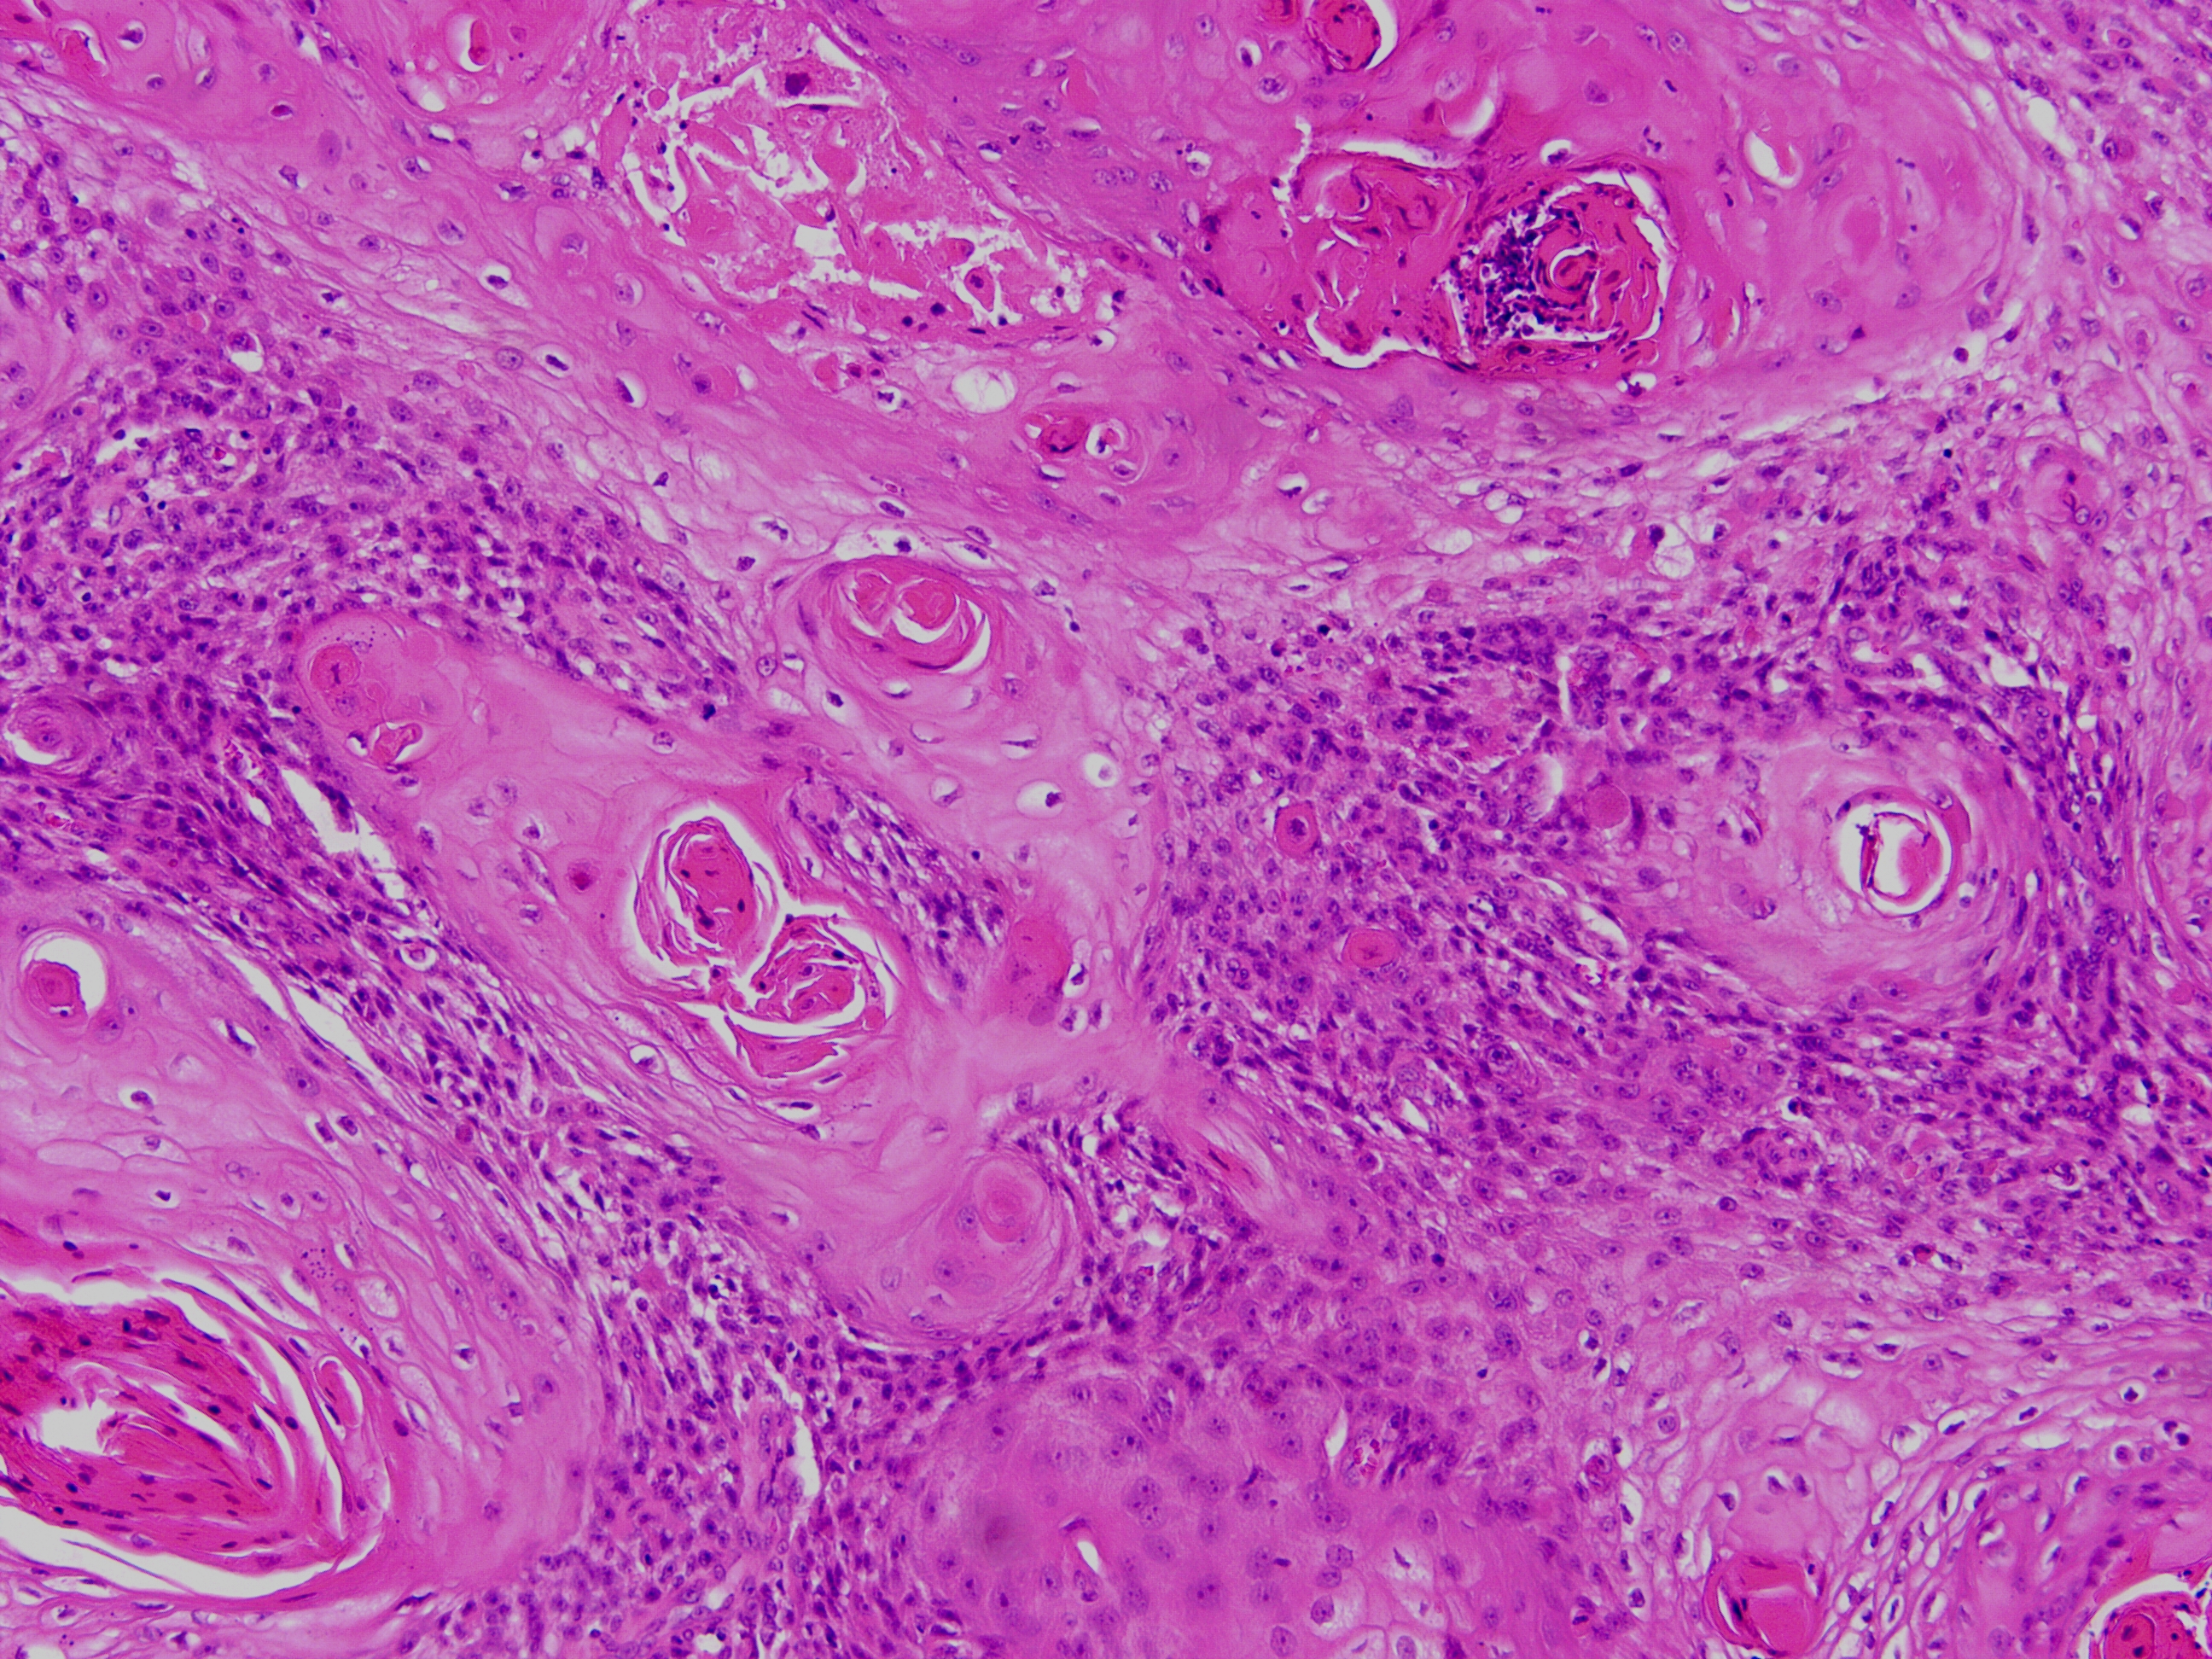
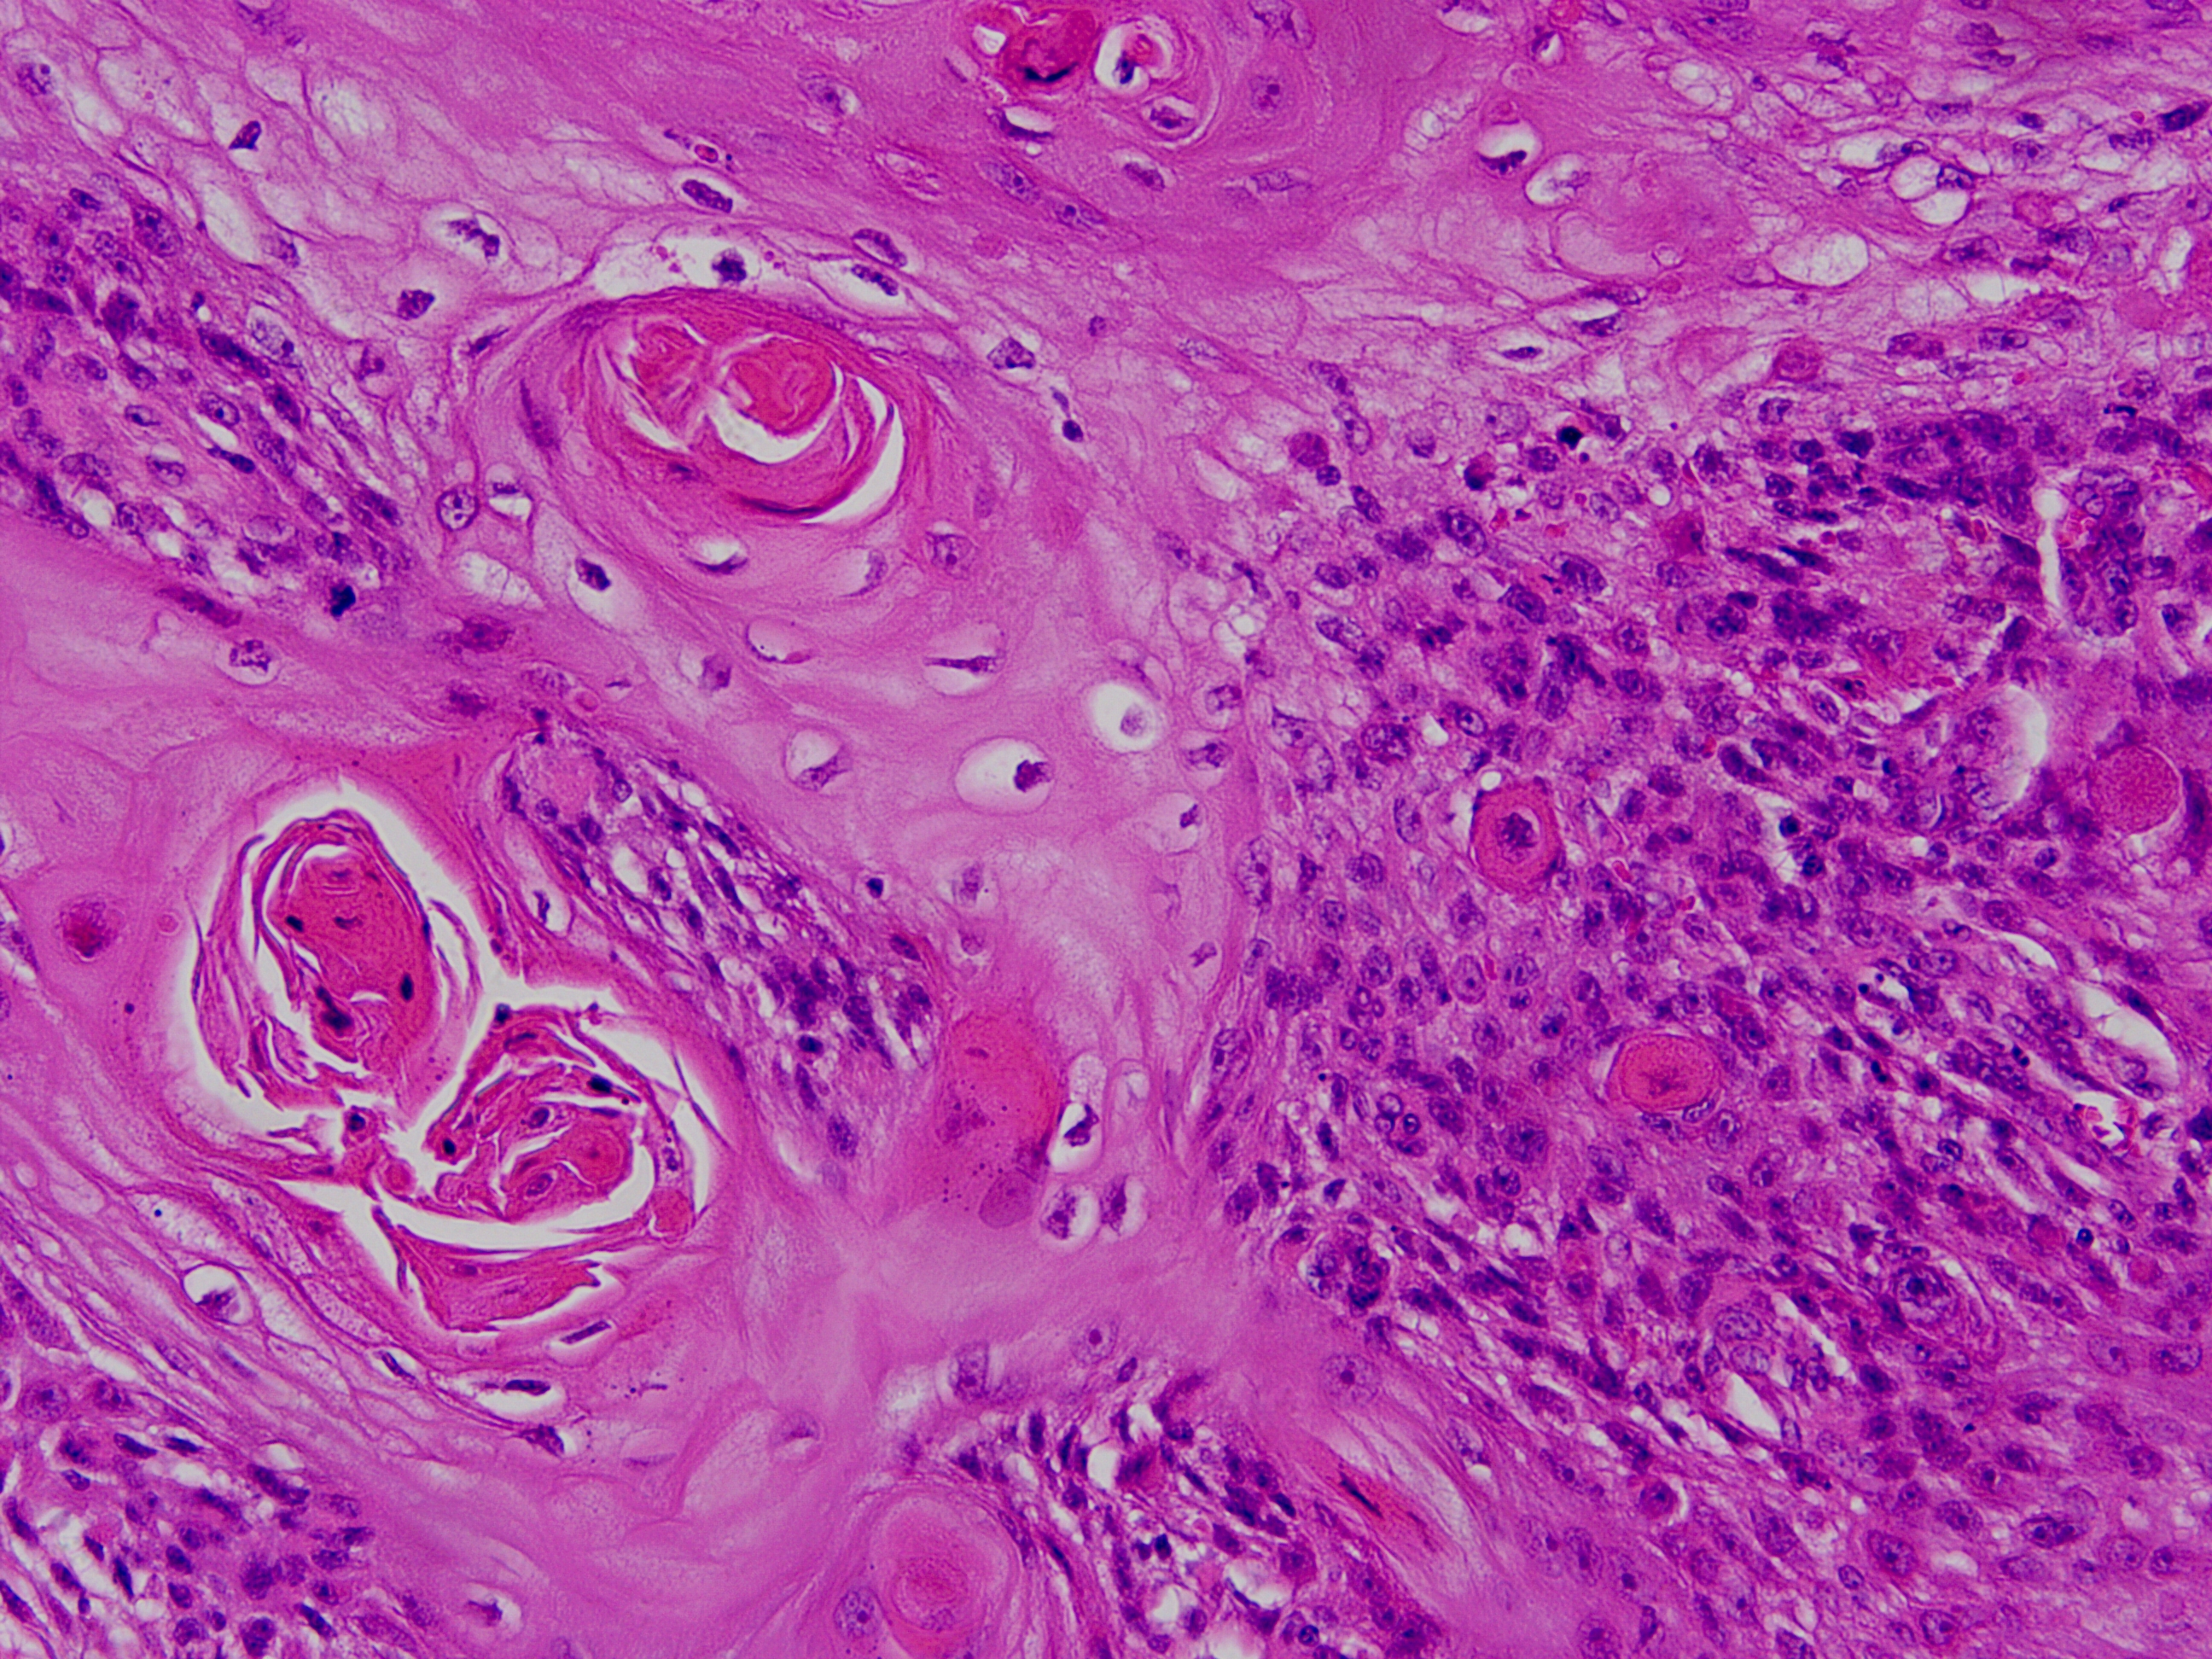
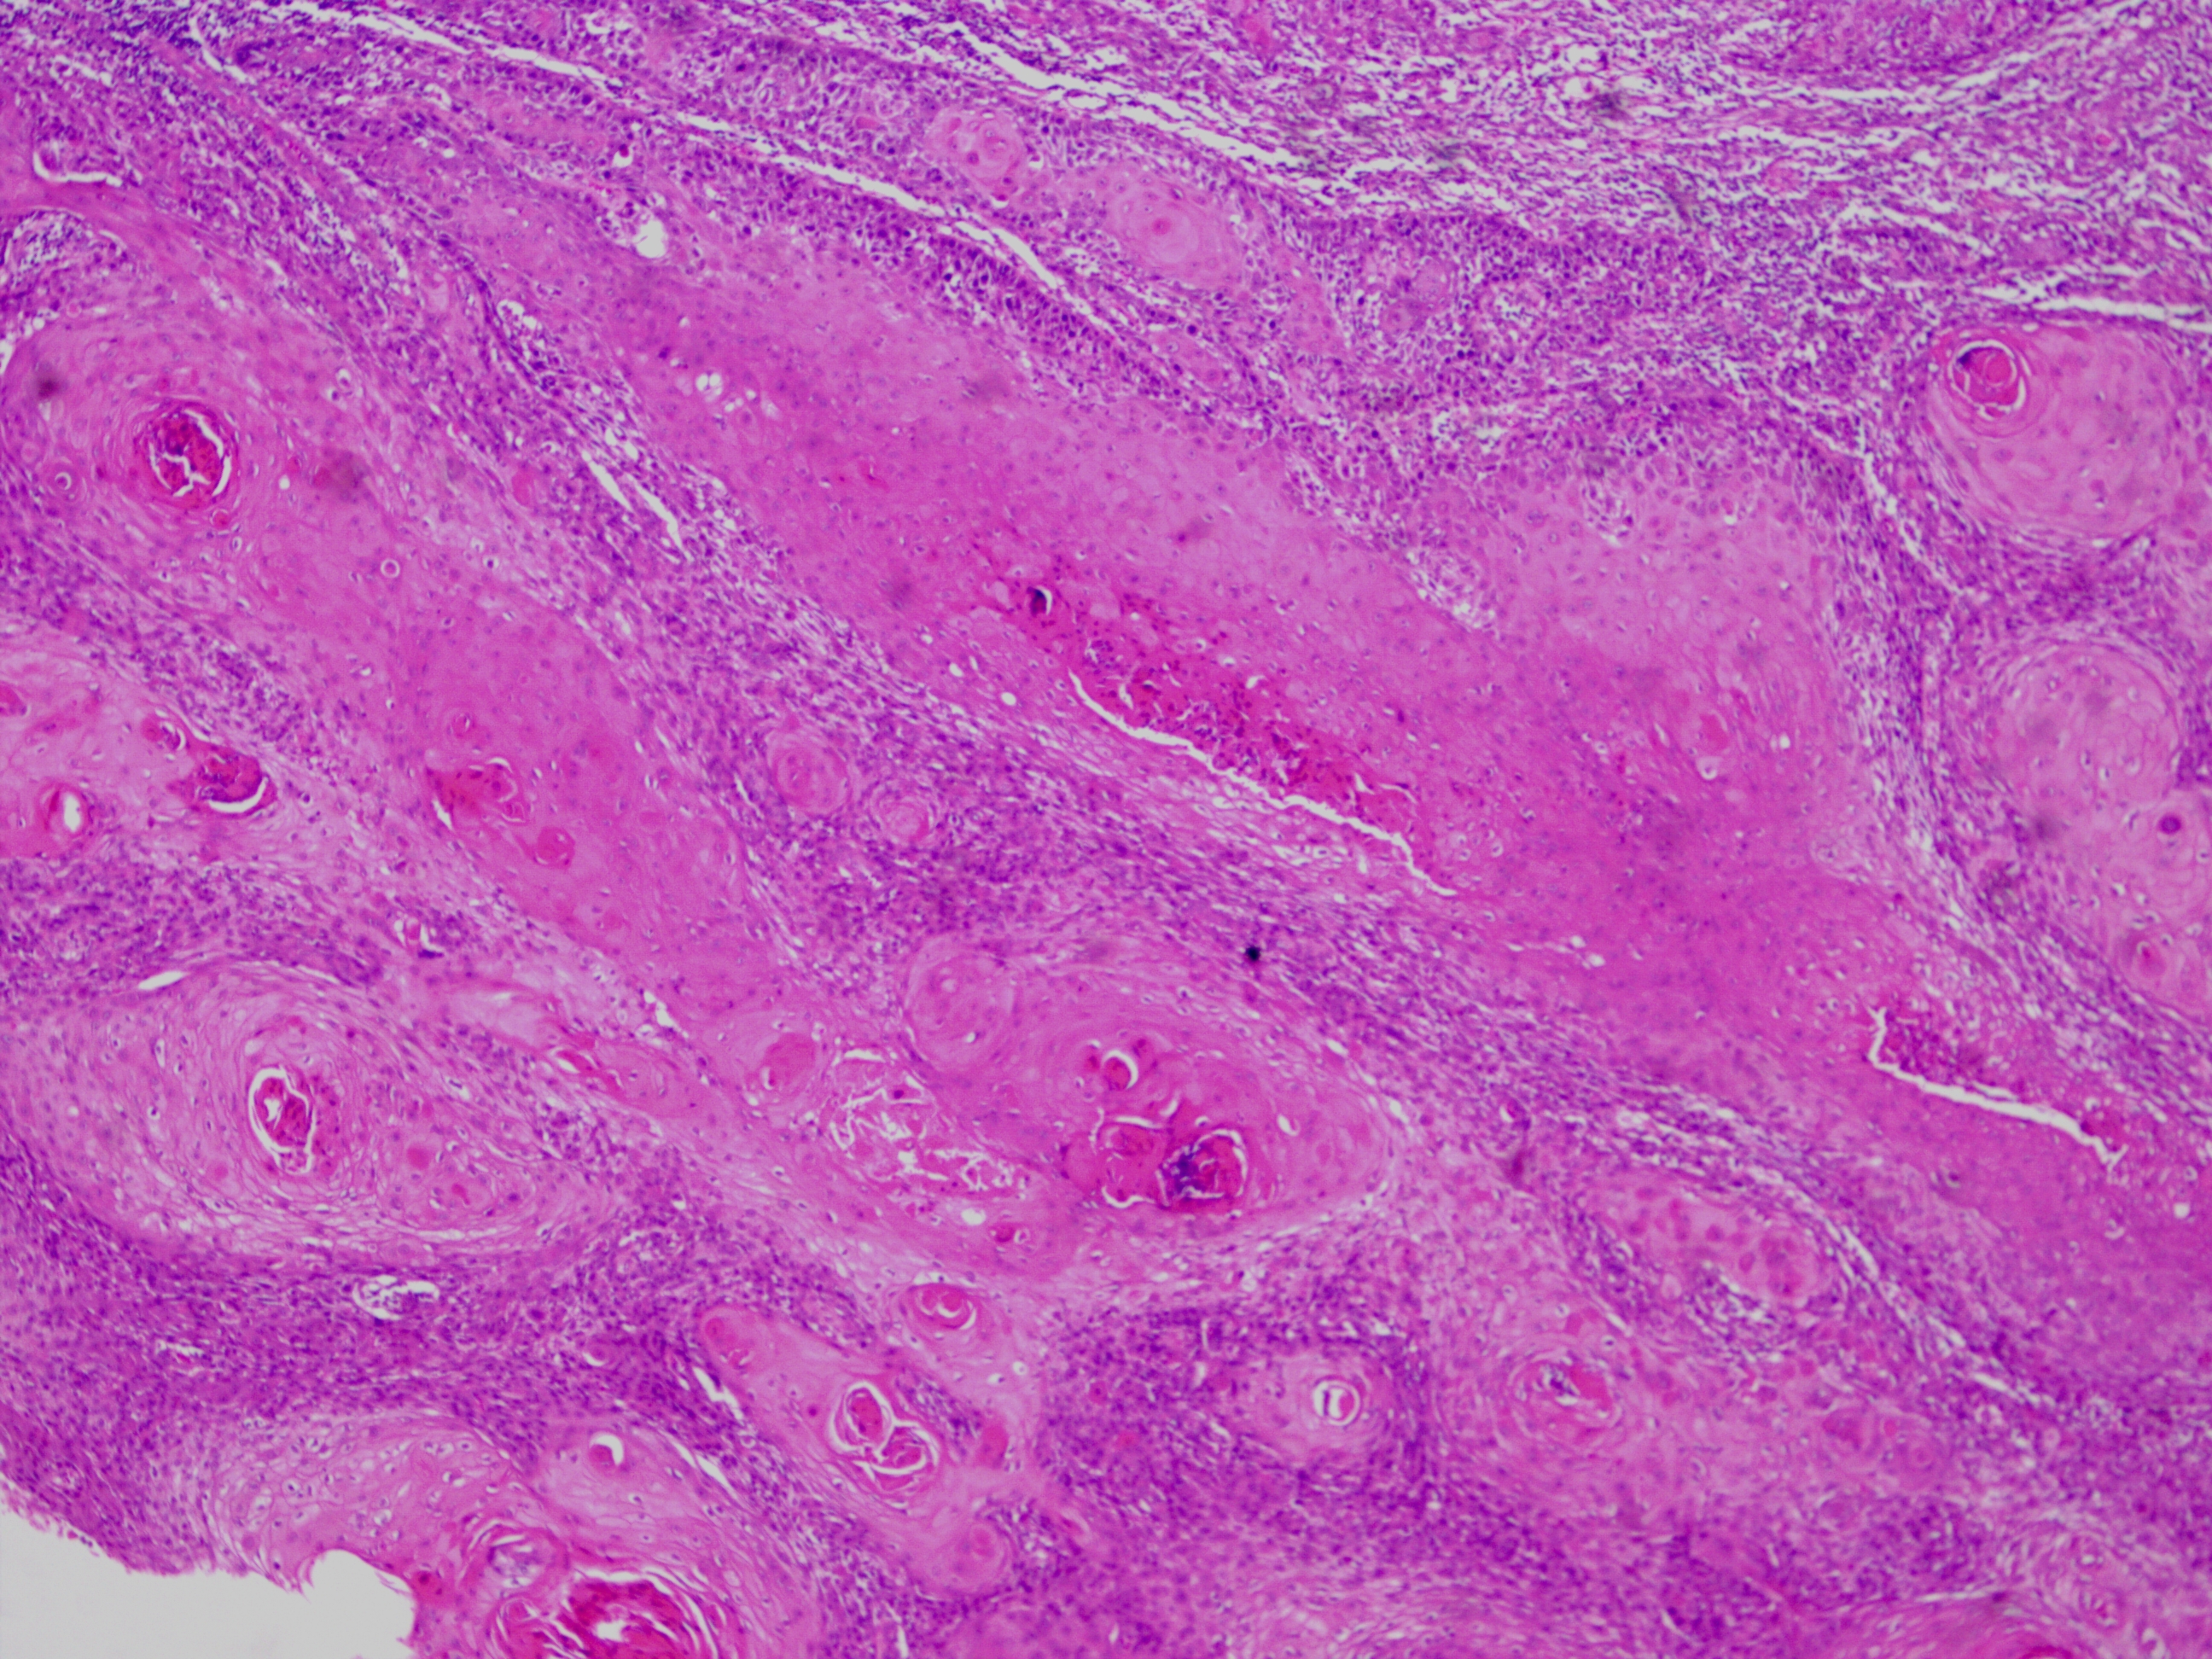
Hematoxylin and eosin section from the gingiva or jaw, with the core of the tumor photographed through the microscope with objectives of 10×, 20× and 4×, in that order.
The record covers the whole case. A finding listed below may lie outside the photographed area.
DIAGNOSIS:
Moderately differentiated squamous cell carcinoma of the gingiva or jaw.
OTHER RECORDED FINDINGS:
The patient's record lists lymph node metastasis. No evidence of perineural invasion or vascular invasion is recorded. The record gives the resection margin as negative.